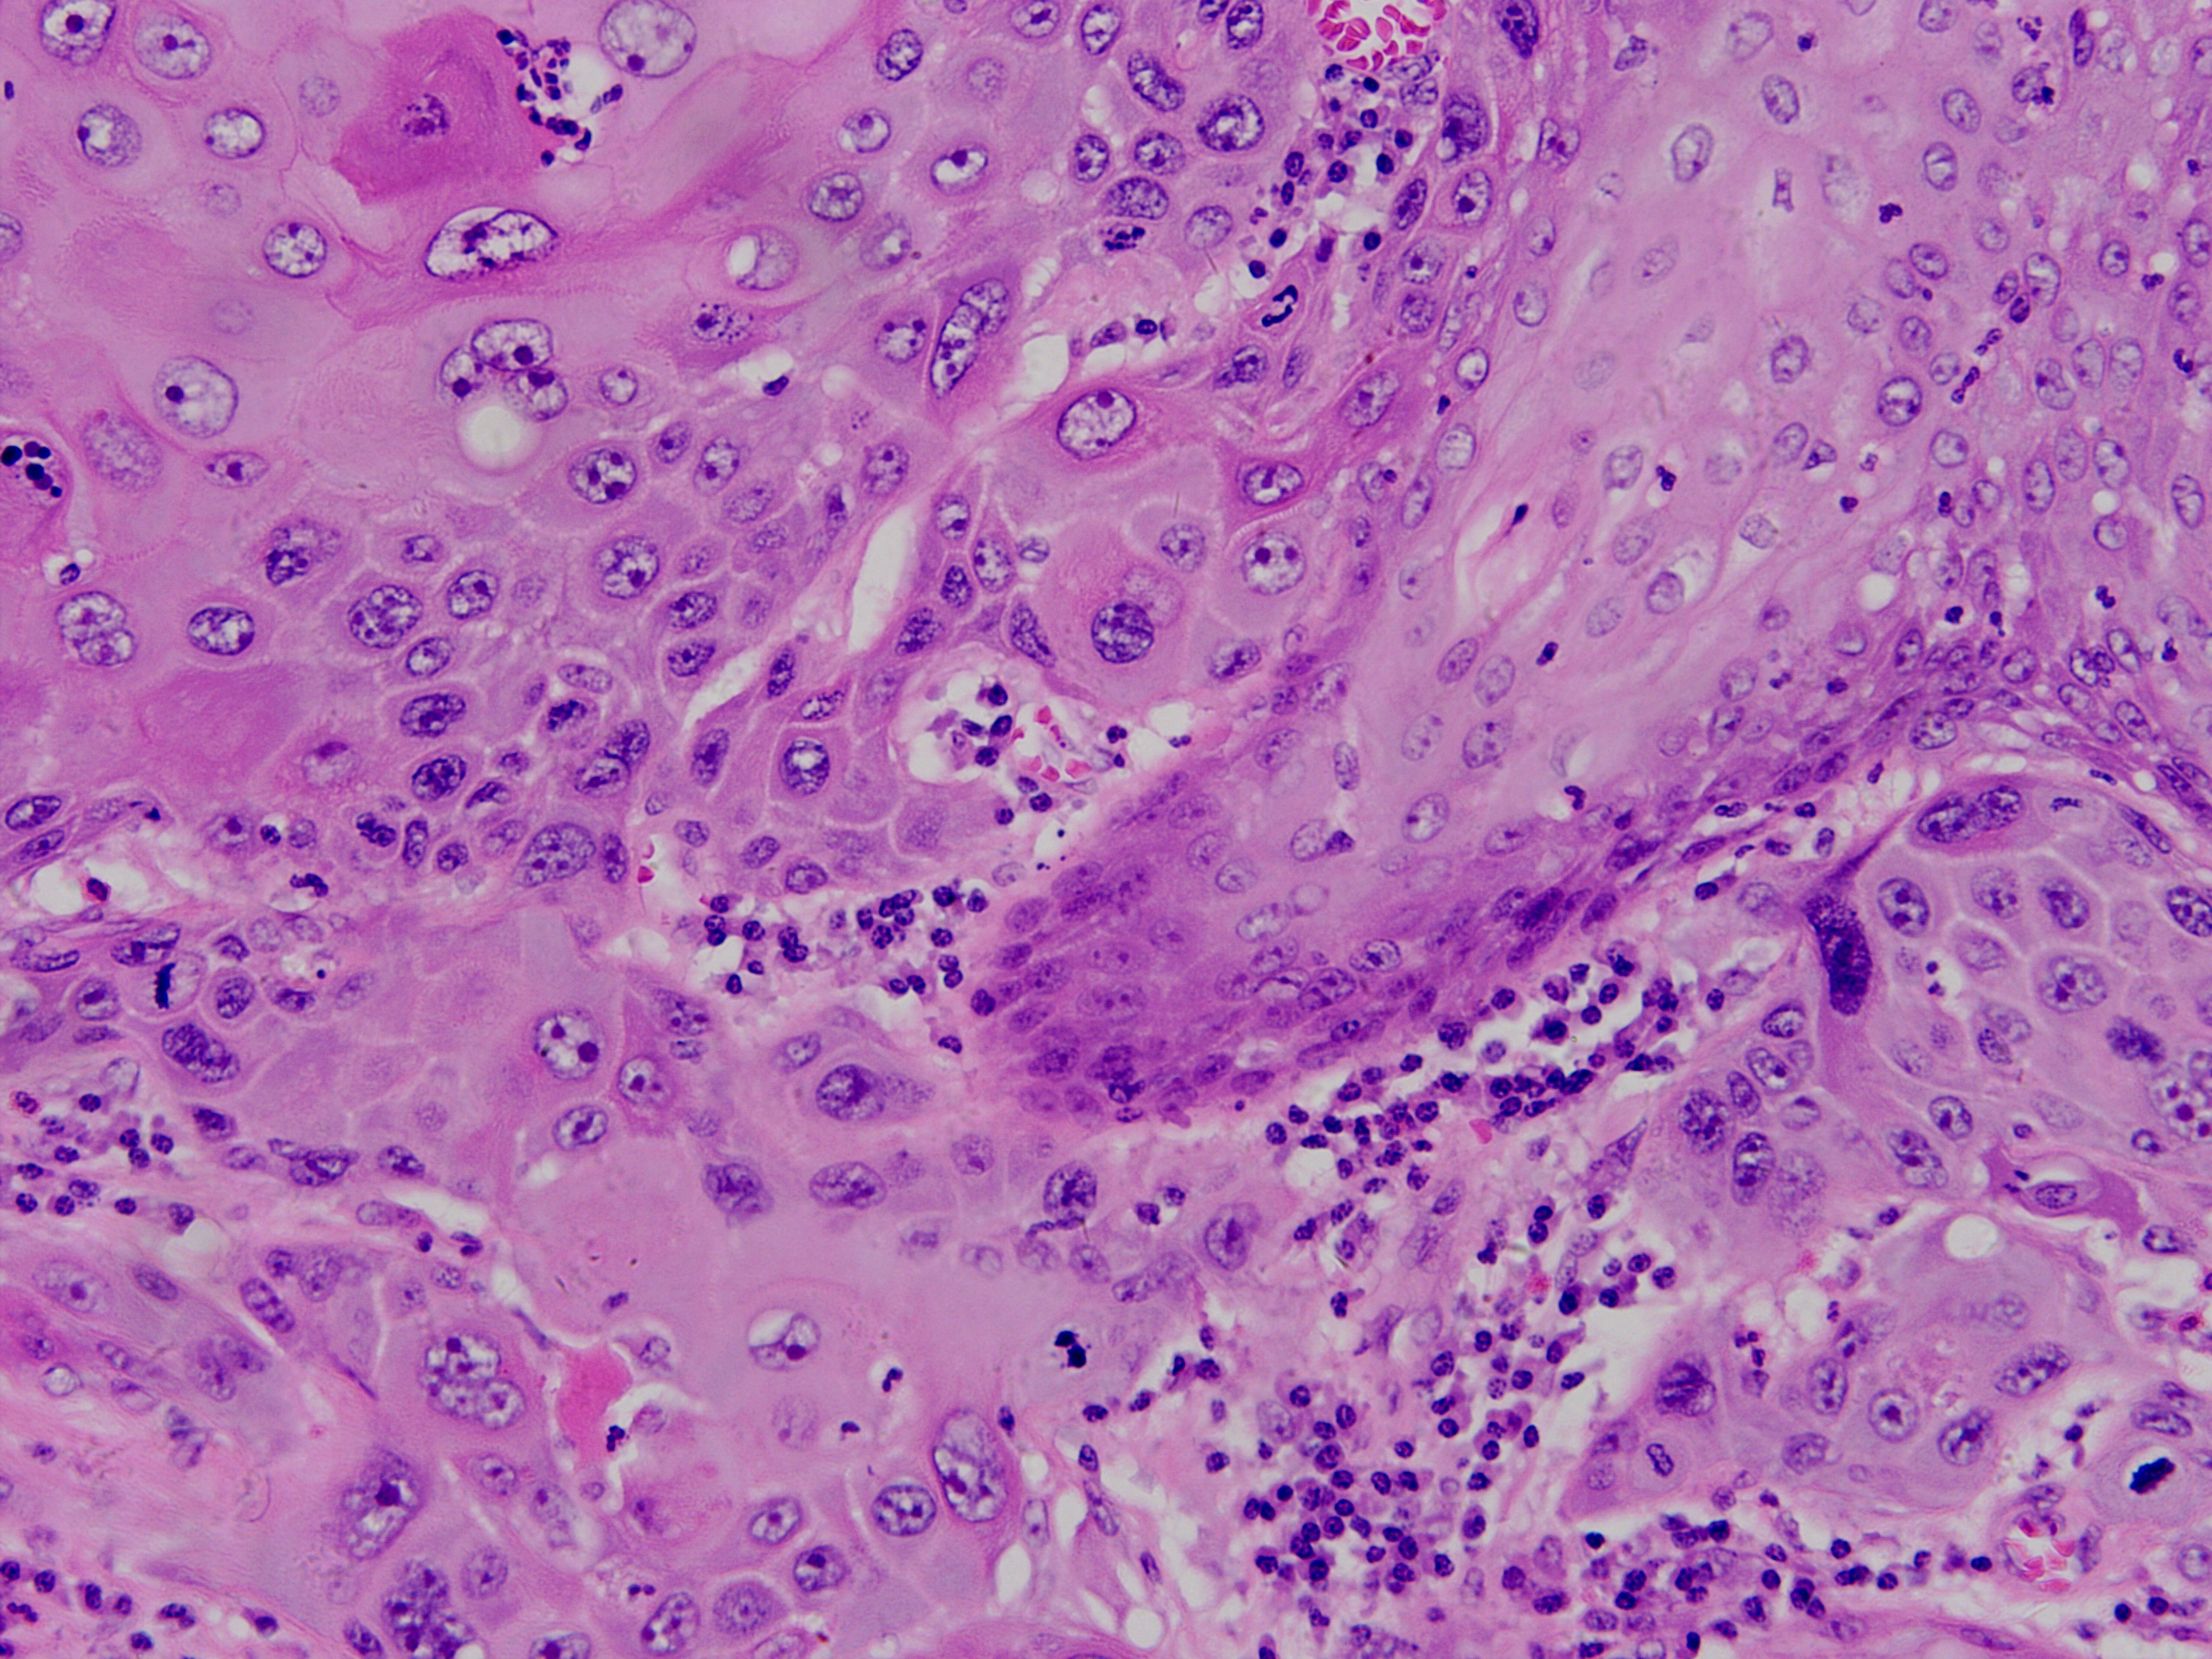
View 1: ×200.
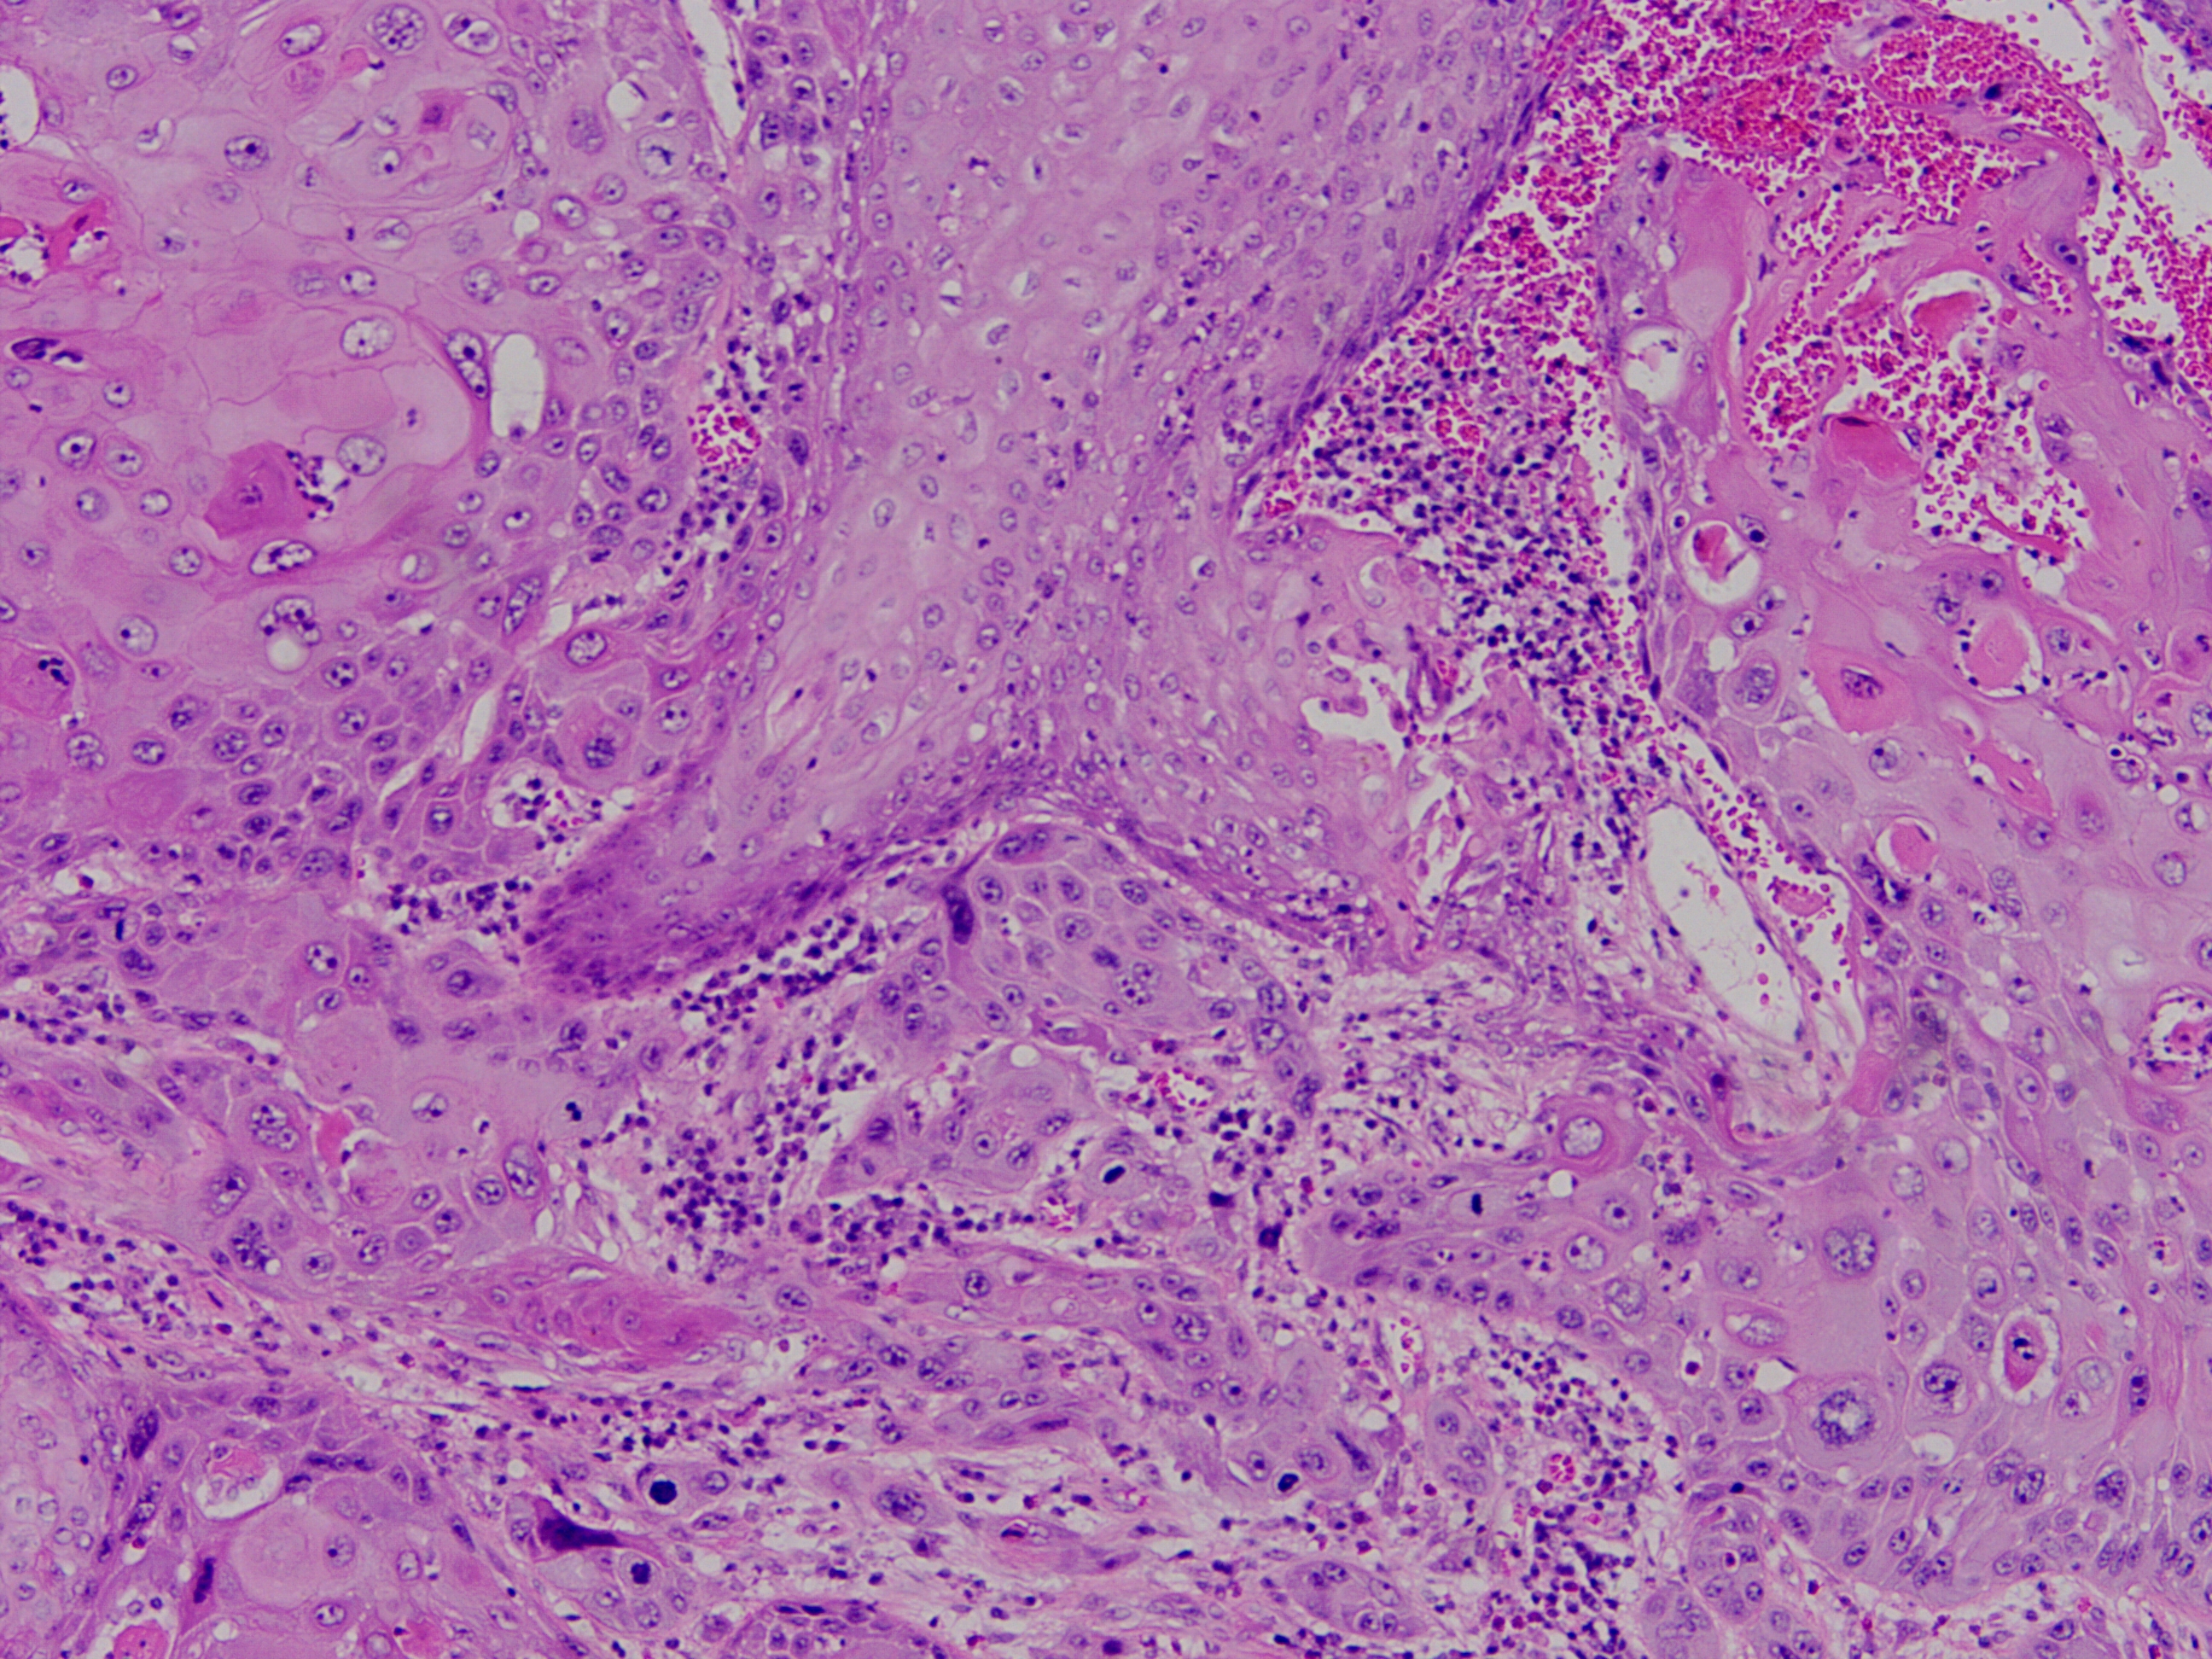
View 2: ×100.
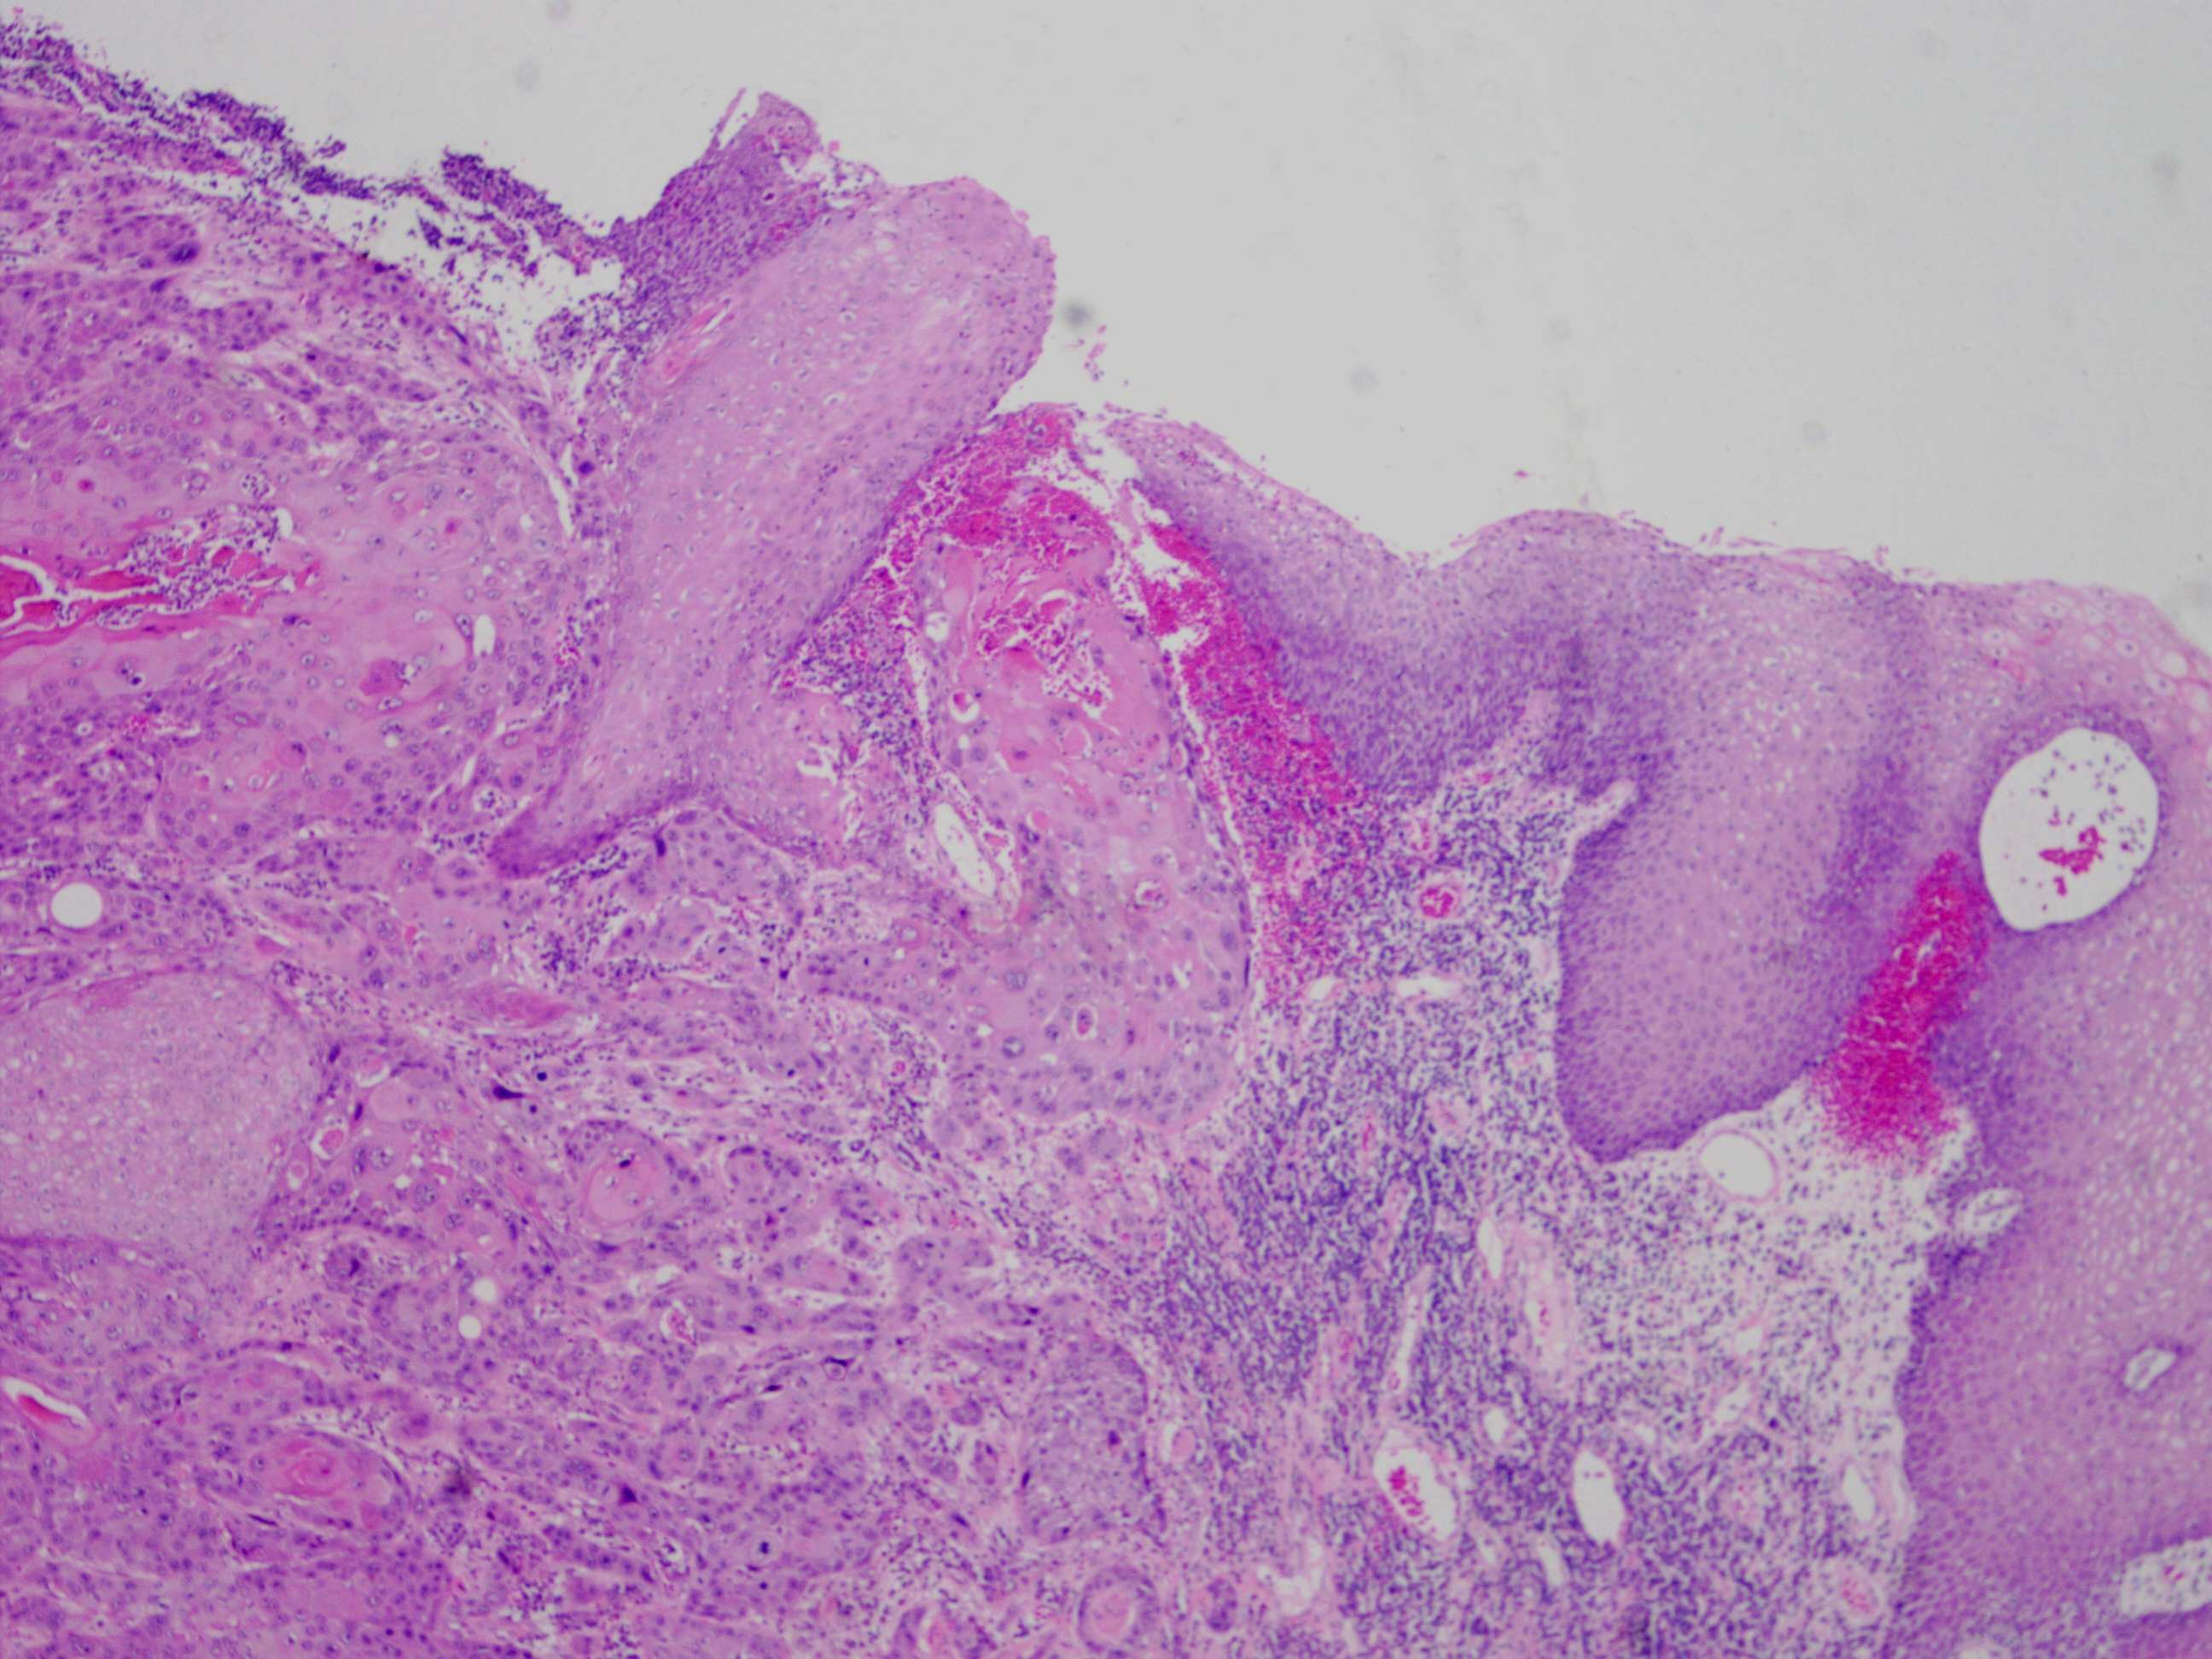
View 3: ×40.
H&E-stained tissue from a patient who had surgery for a lesion of the tongue. The photos show the tumor.
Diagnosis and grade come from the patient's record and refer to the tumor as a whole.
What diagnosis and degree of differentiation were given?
Well differentiated squamous cell carcinoma (G1).